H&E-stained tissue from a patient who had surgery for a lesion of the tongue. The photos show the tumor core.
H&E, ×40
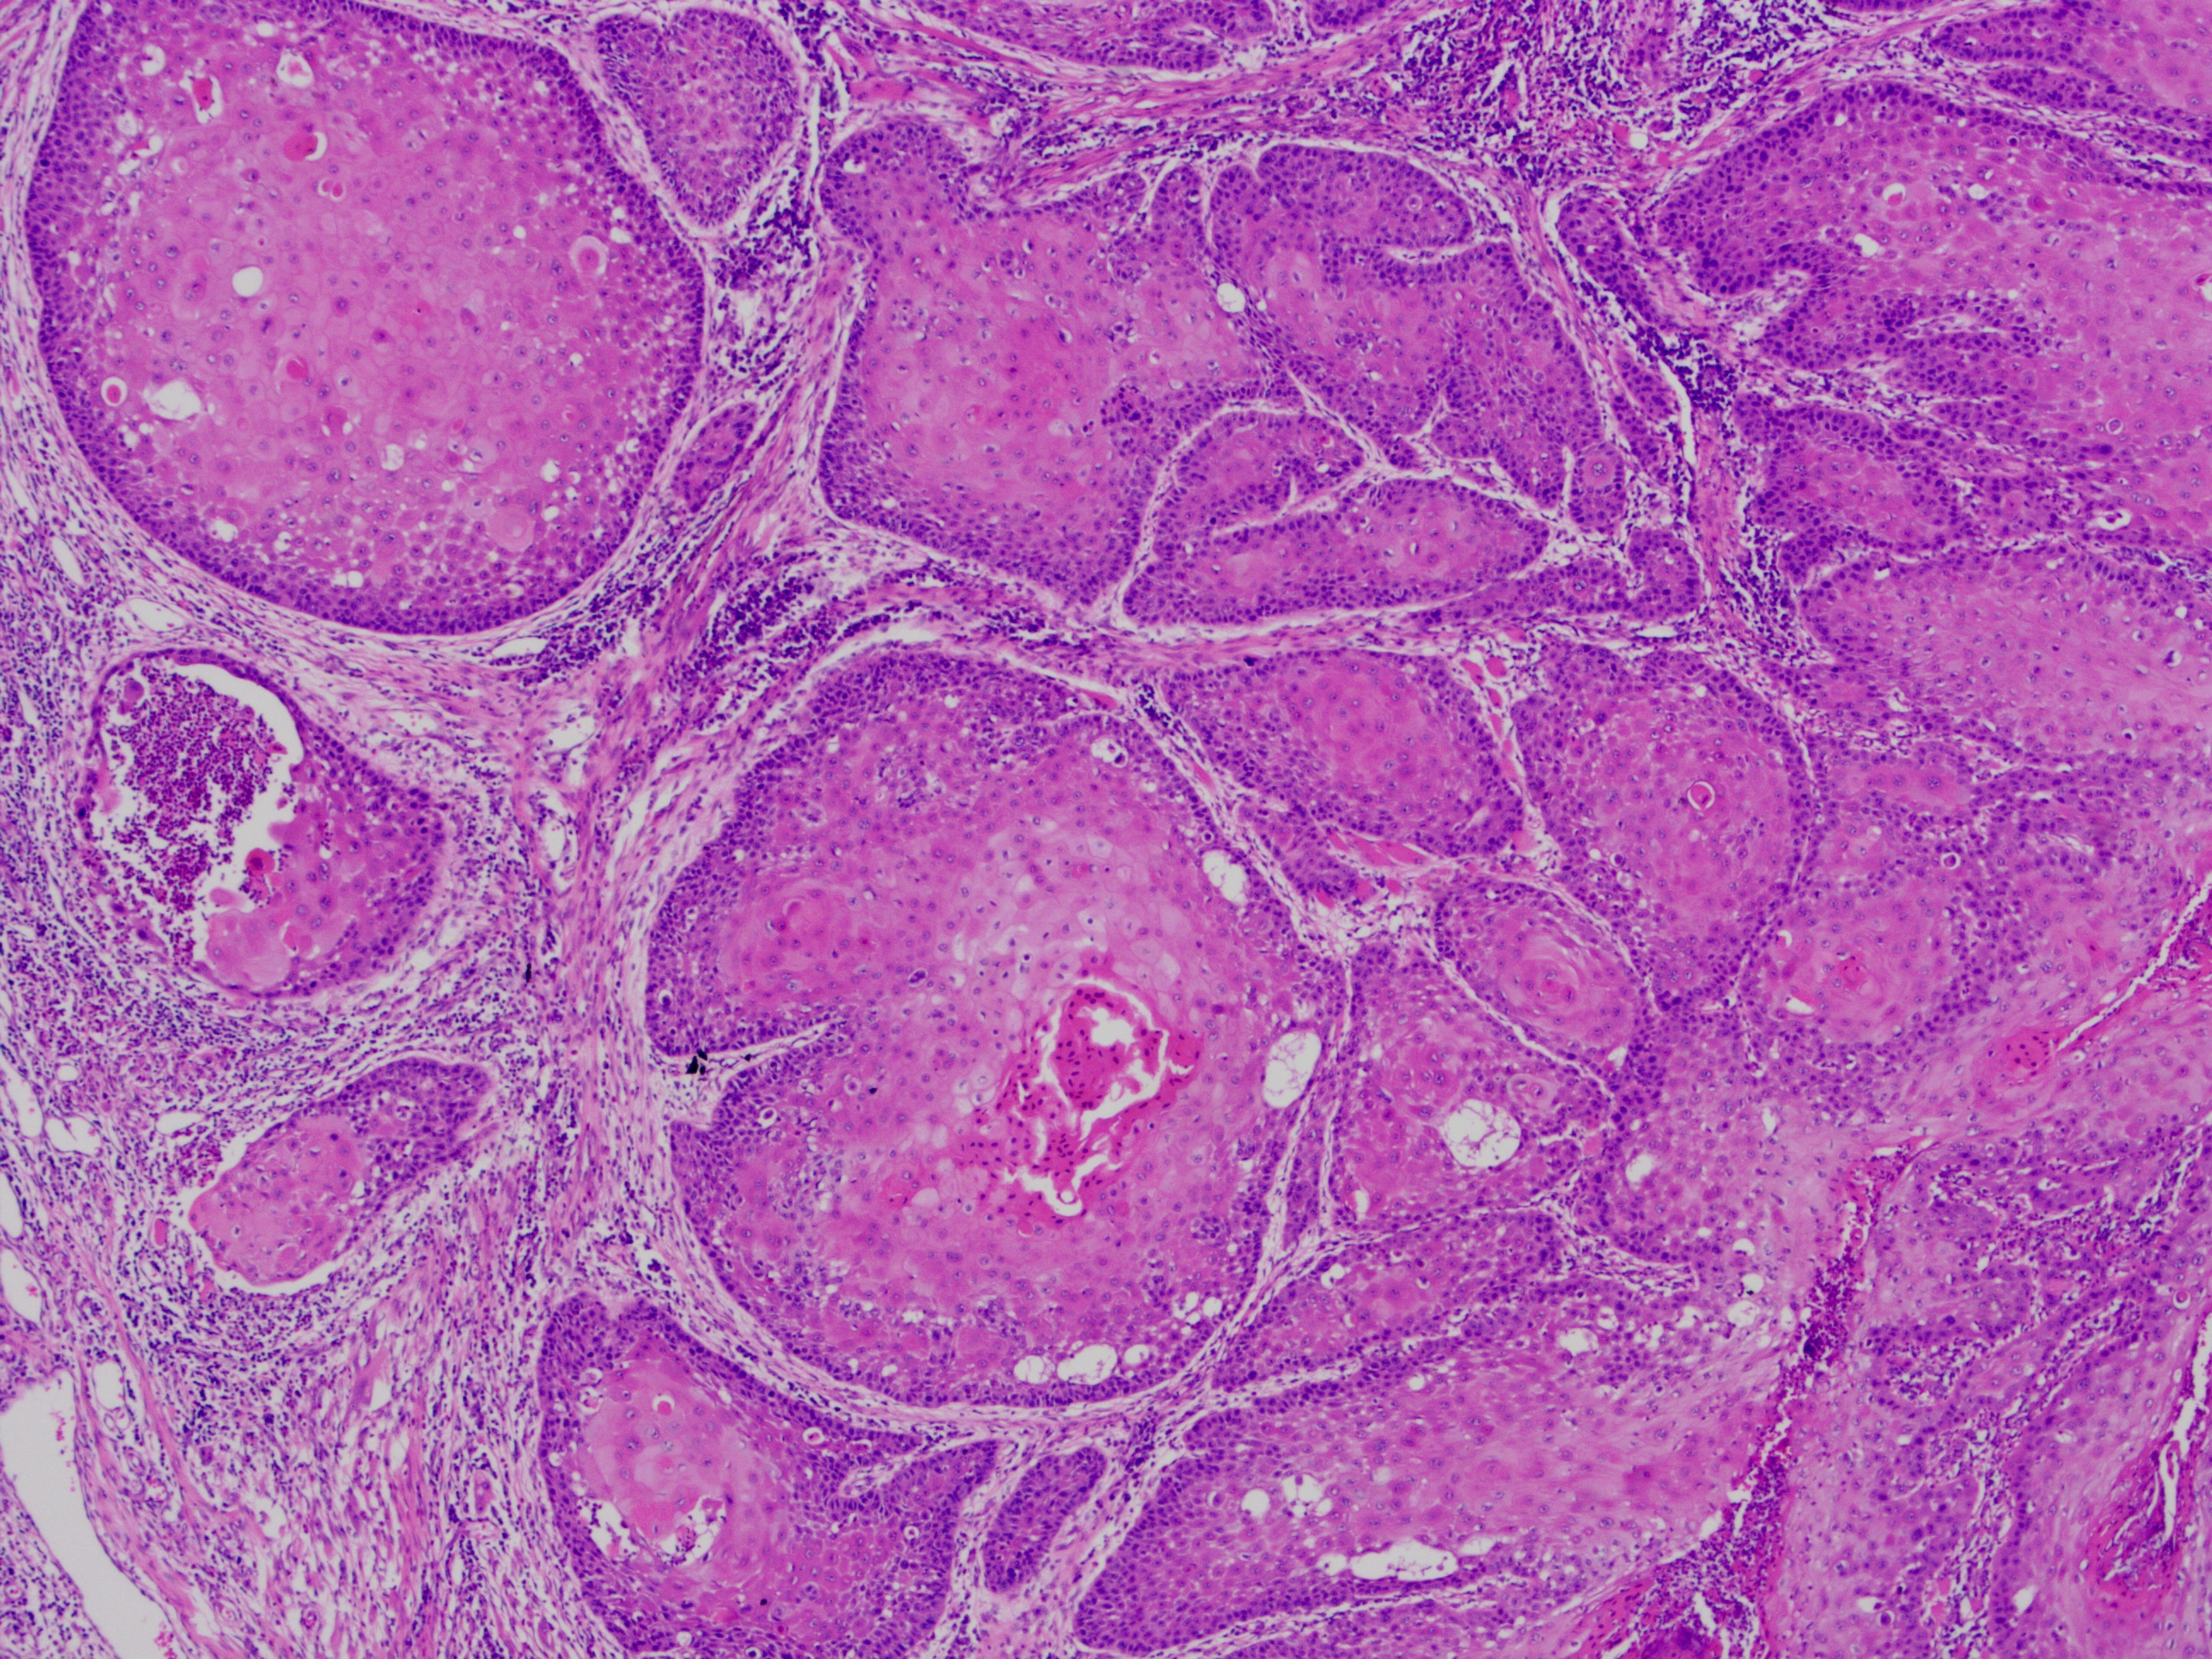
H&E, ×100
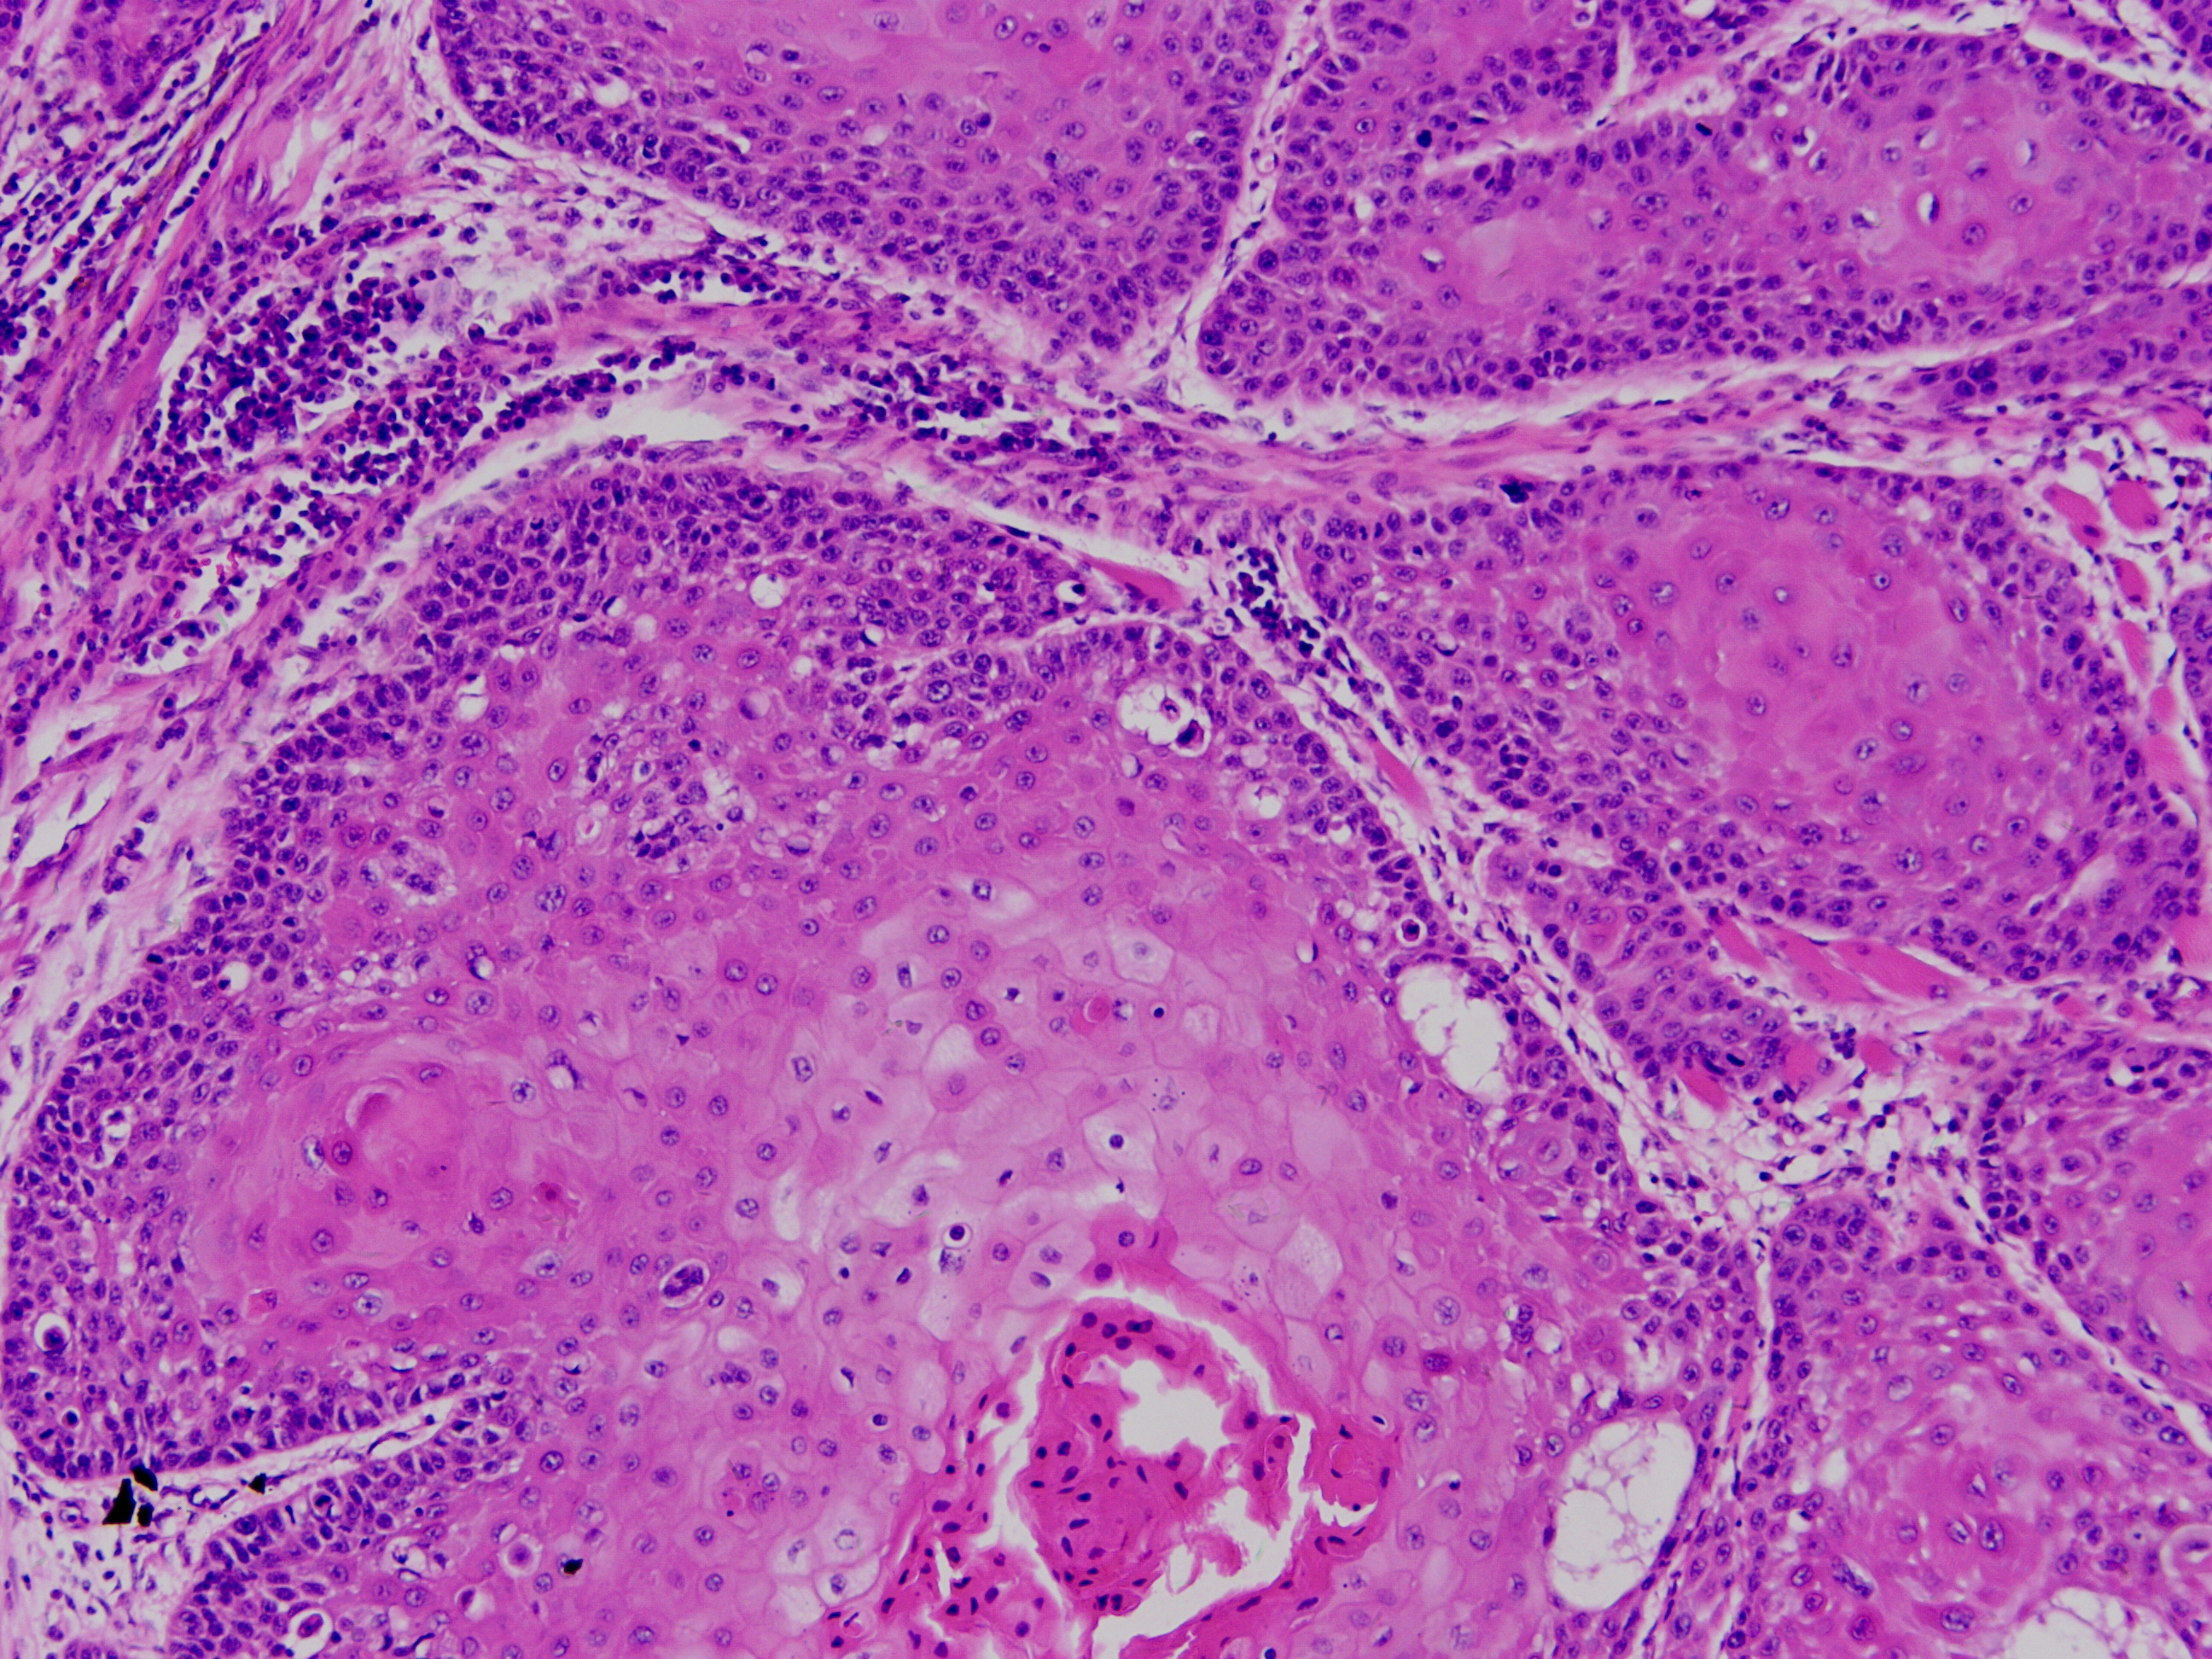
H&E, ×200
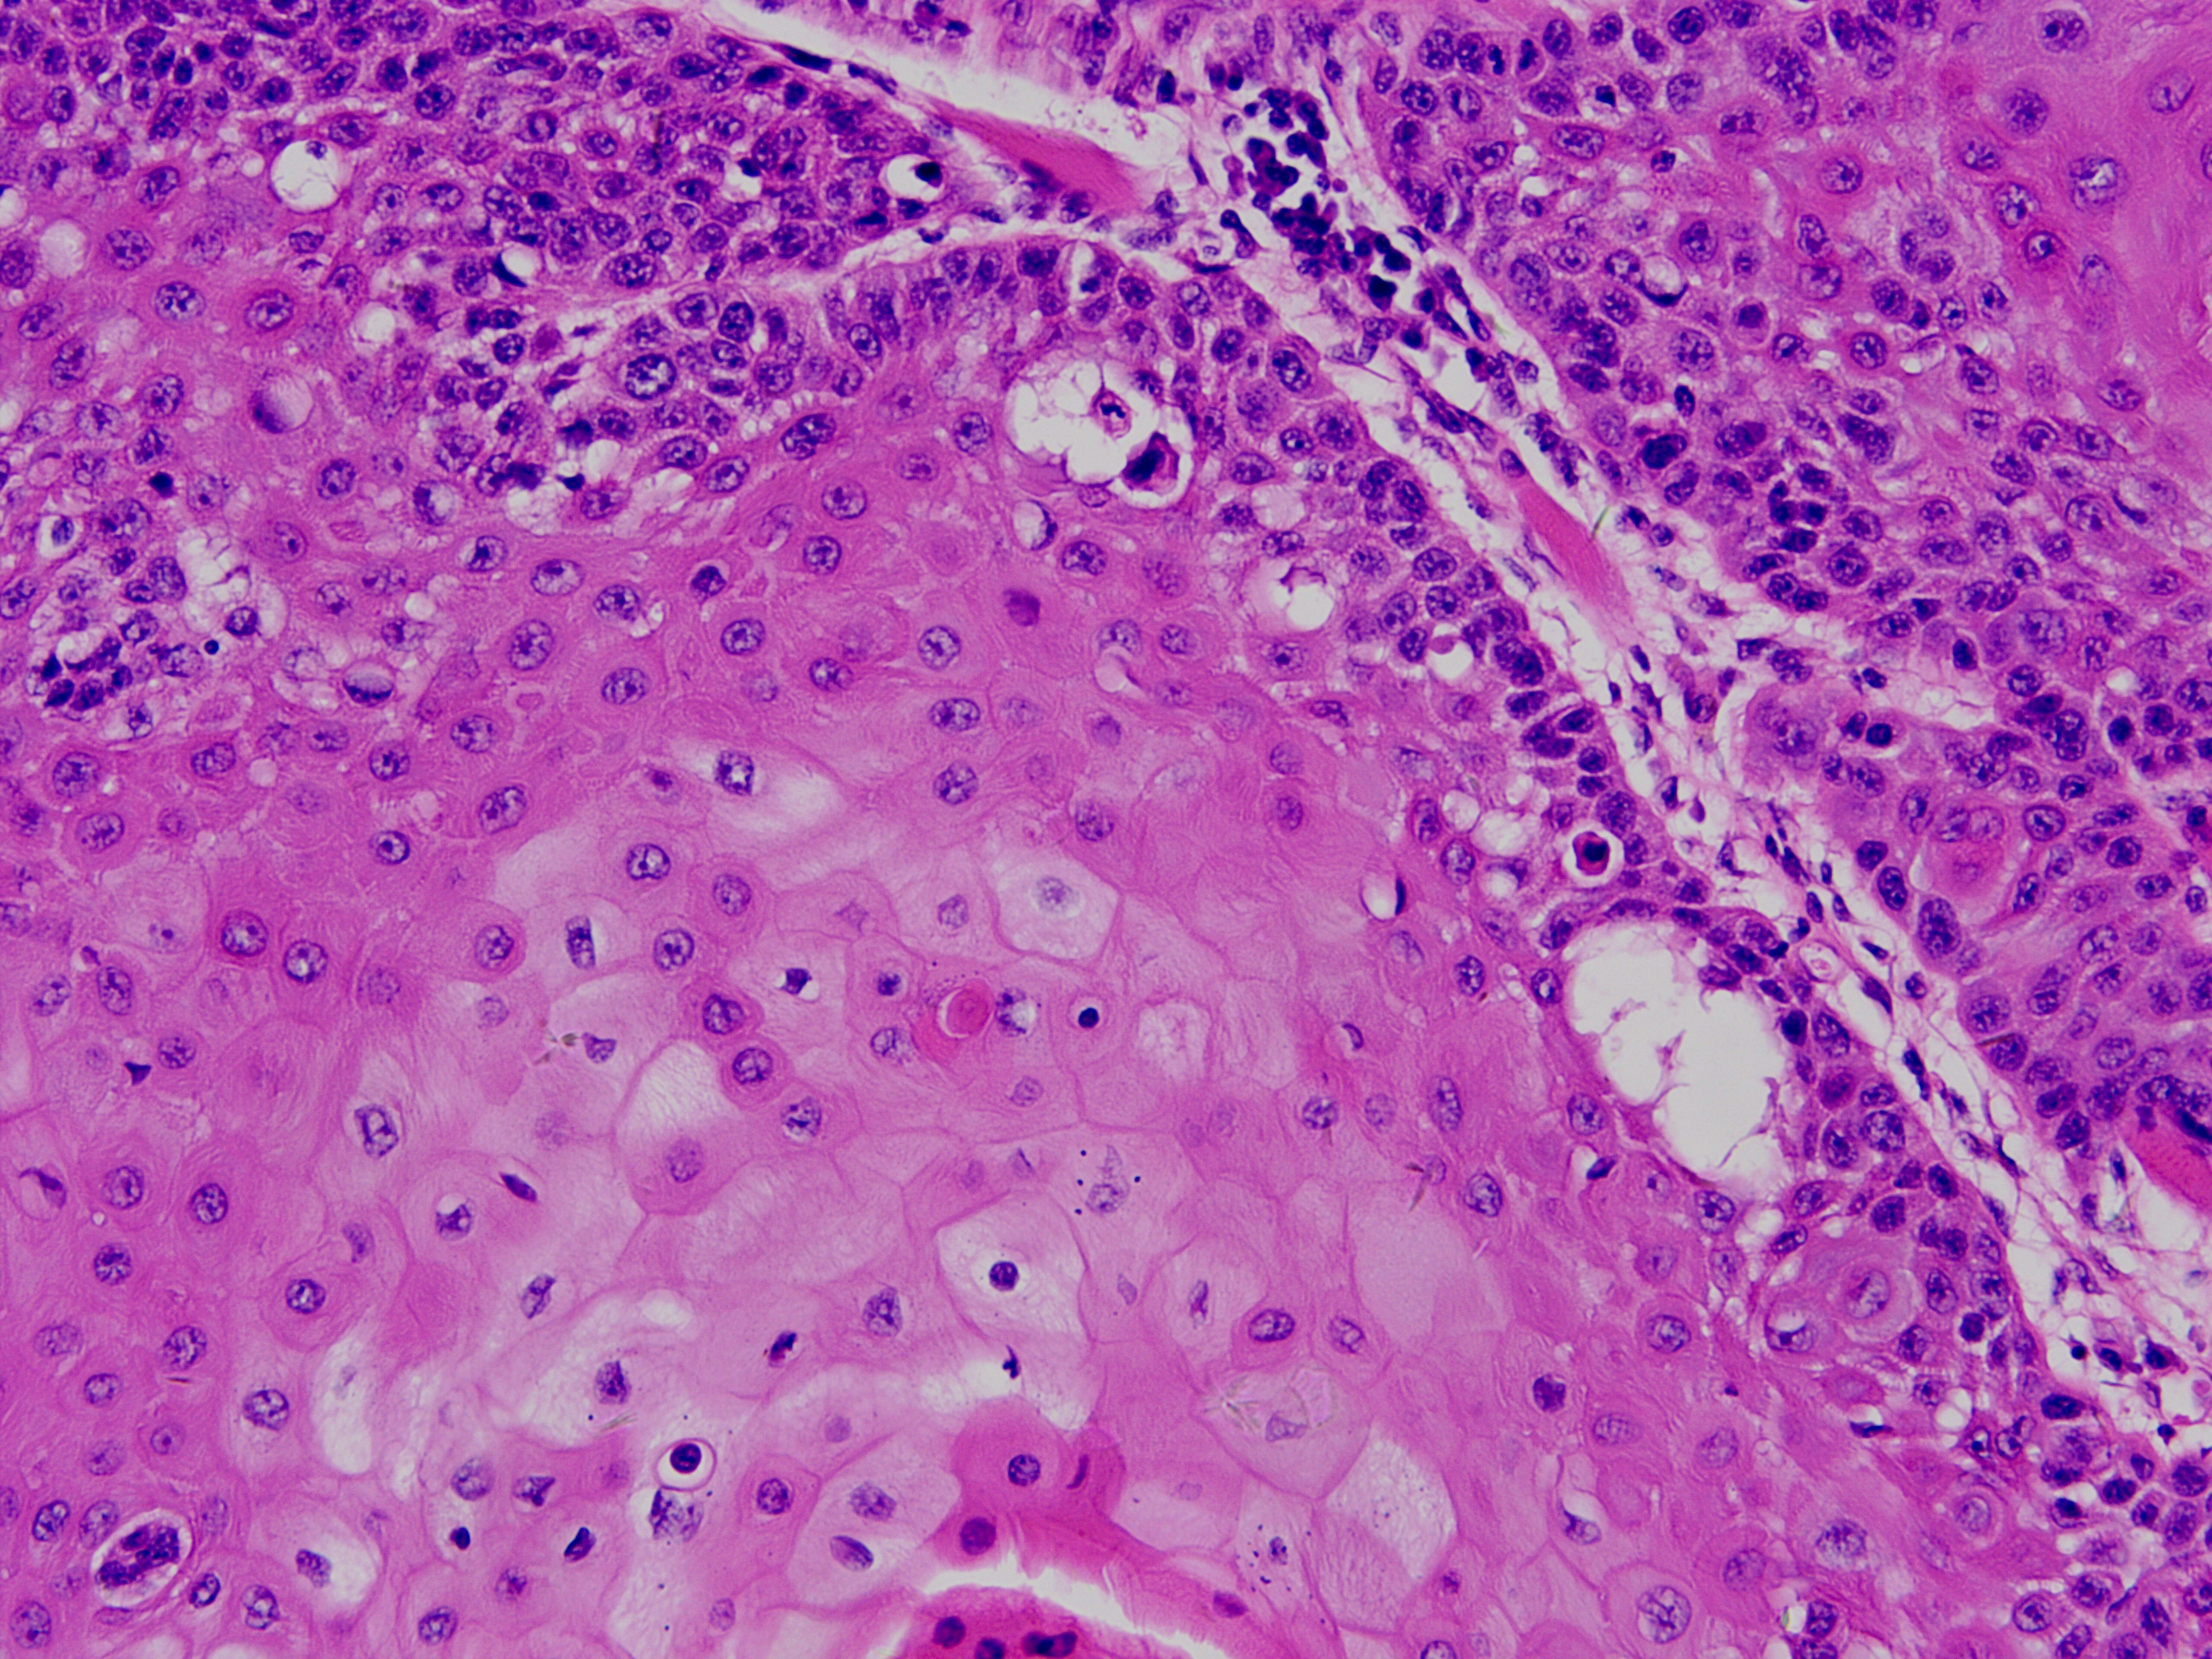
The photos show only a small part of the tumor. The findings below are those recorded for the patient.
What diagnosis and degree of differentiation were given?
Moderately differentiated squamous cell carcinoma of the tongue.
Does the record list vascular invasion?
No, none was recorded.
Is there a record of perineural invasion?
No, none was recorded.
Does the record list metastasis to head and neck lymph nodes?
No.
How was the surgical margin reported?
Negative.